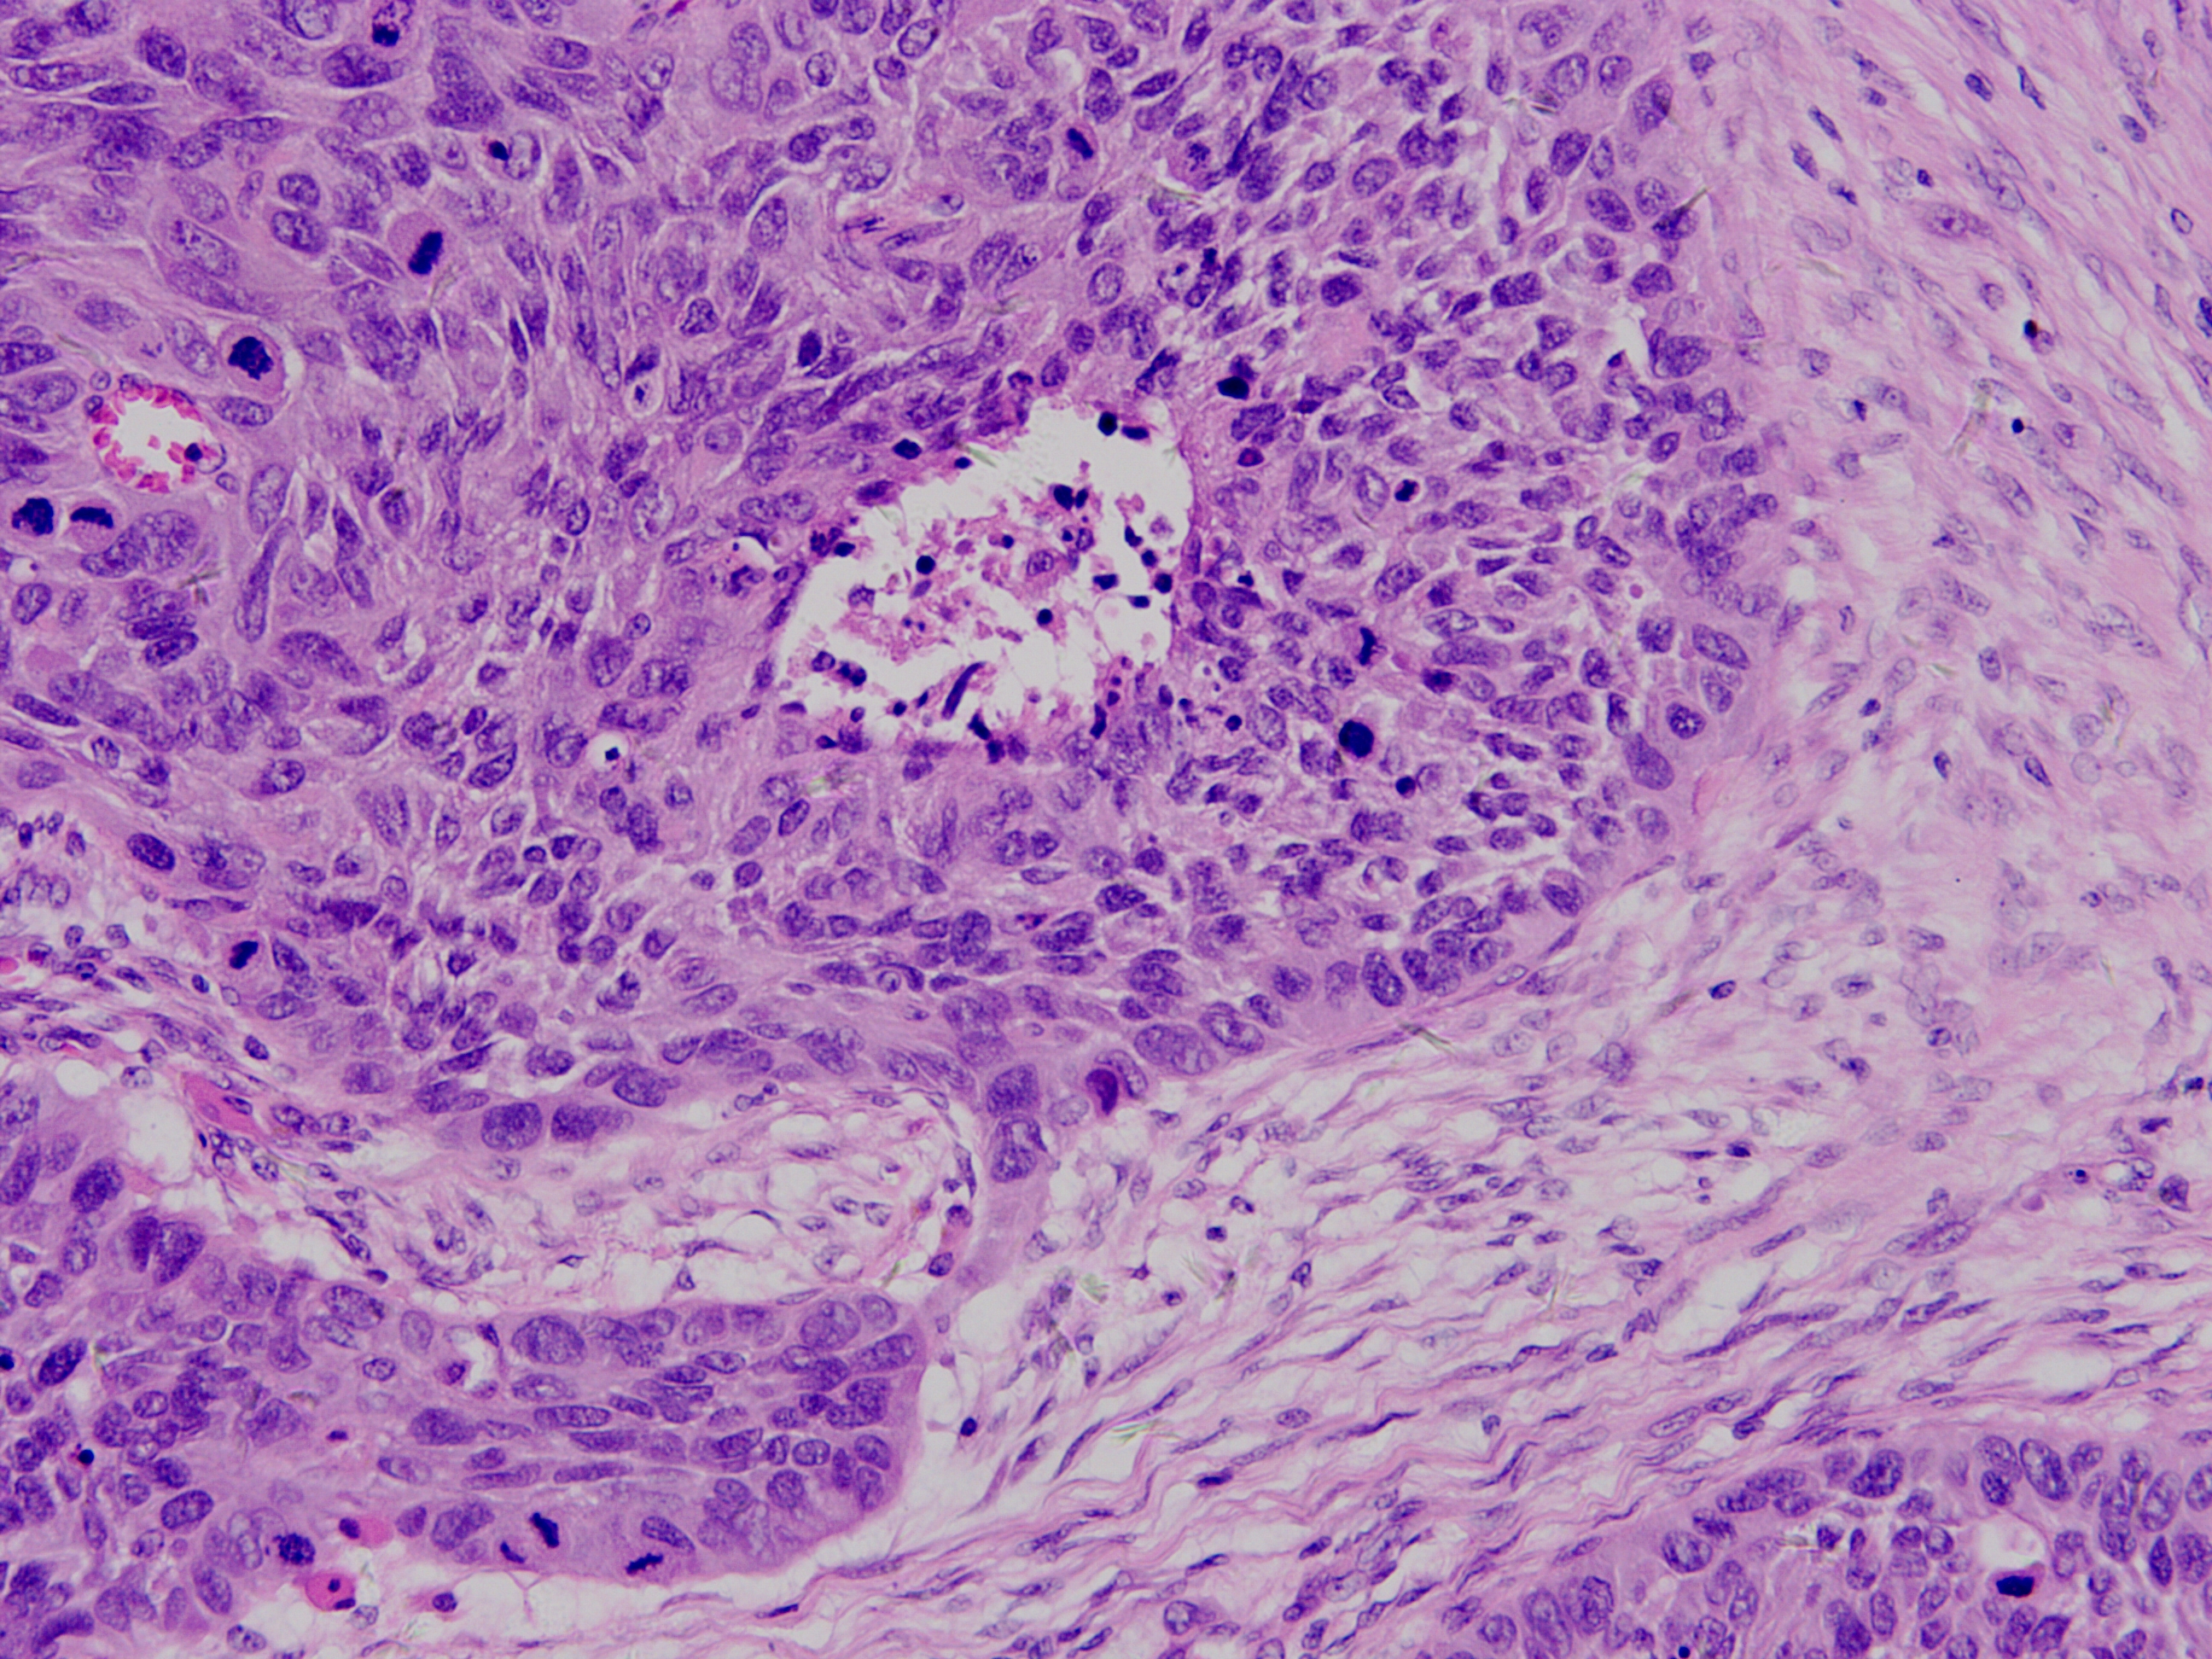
(H&E, ×200)
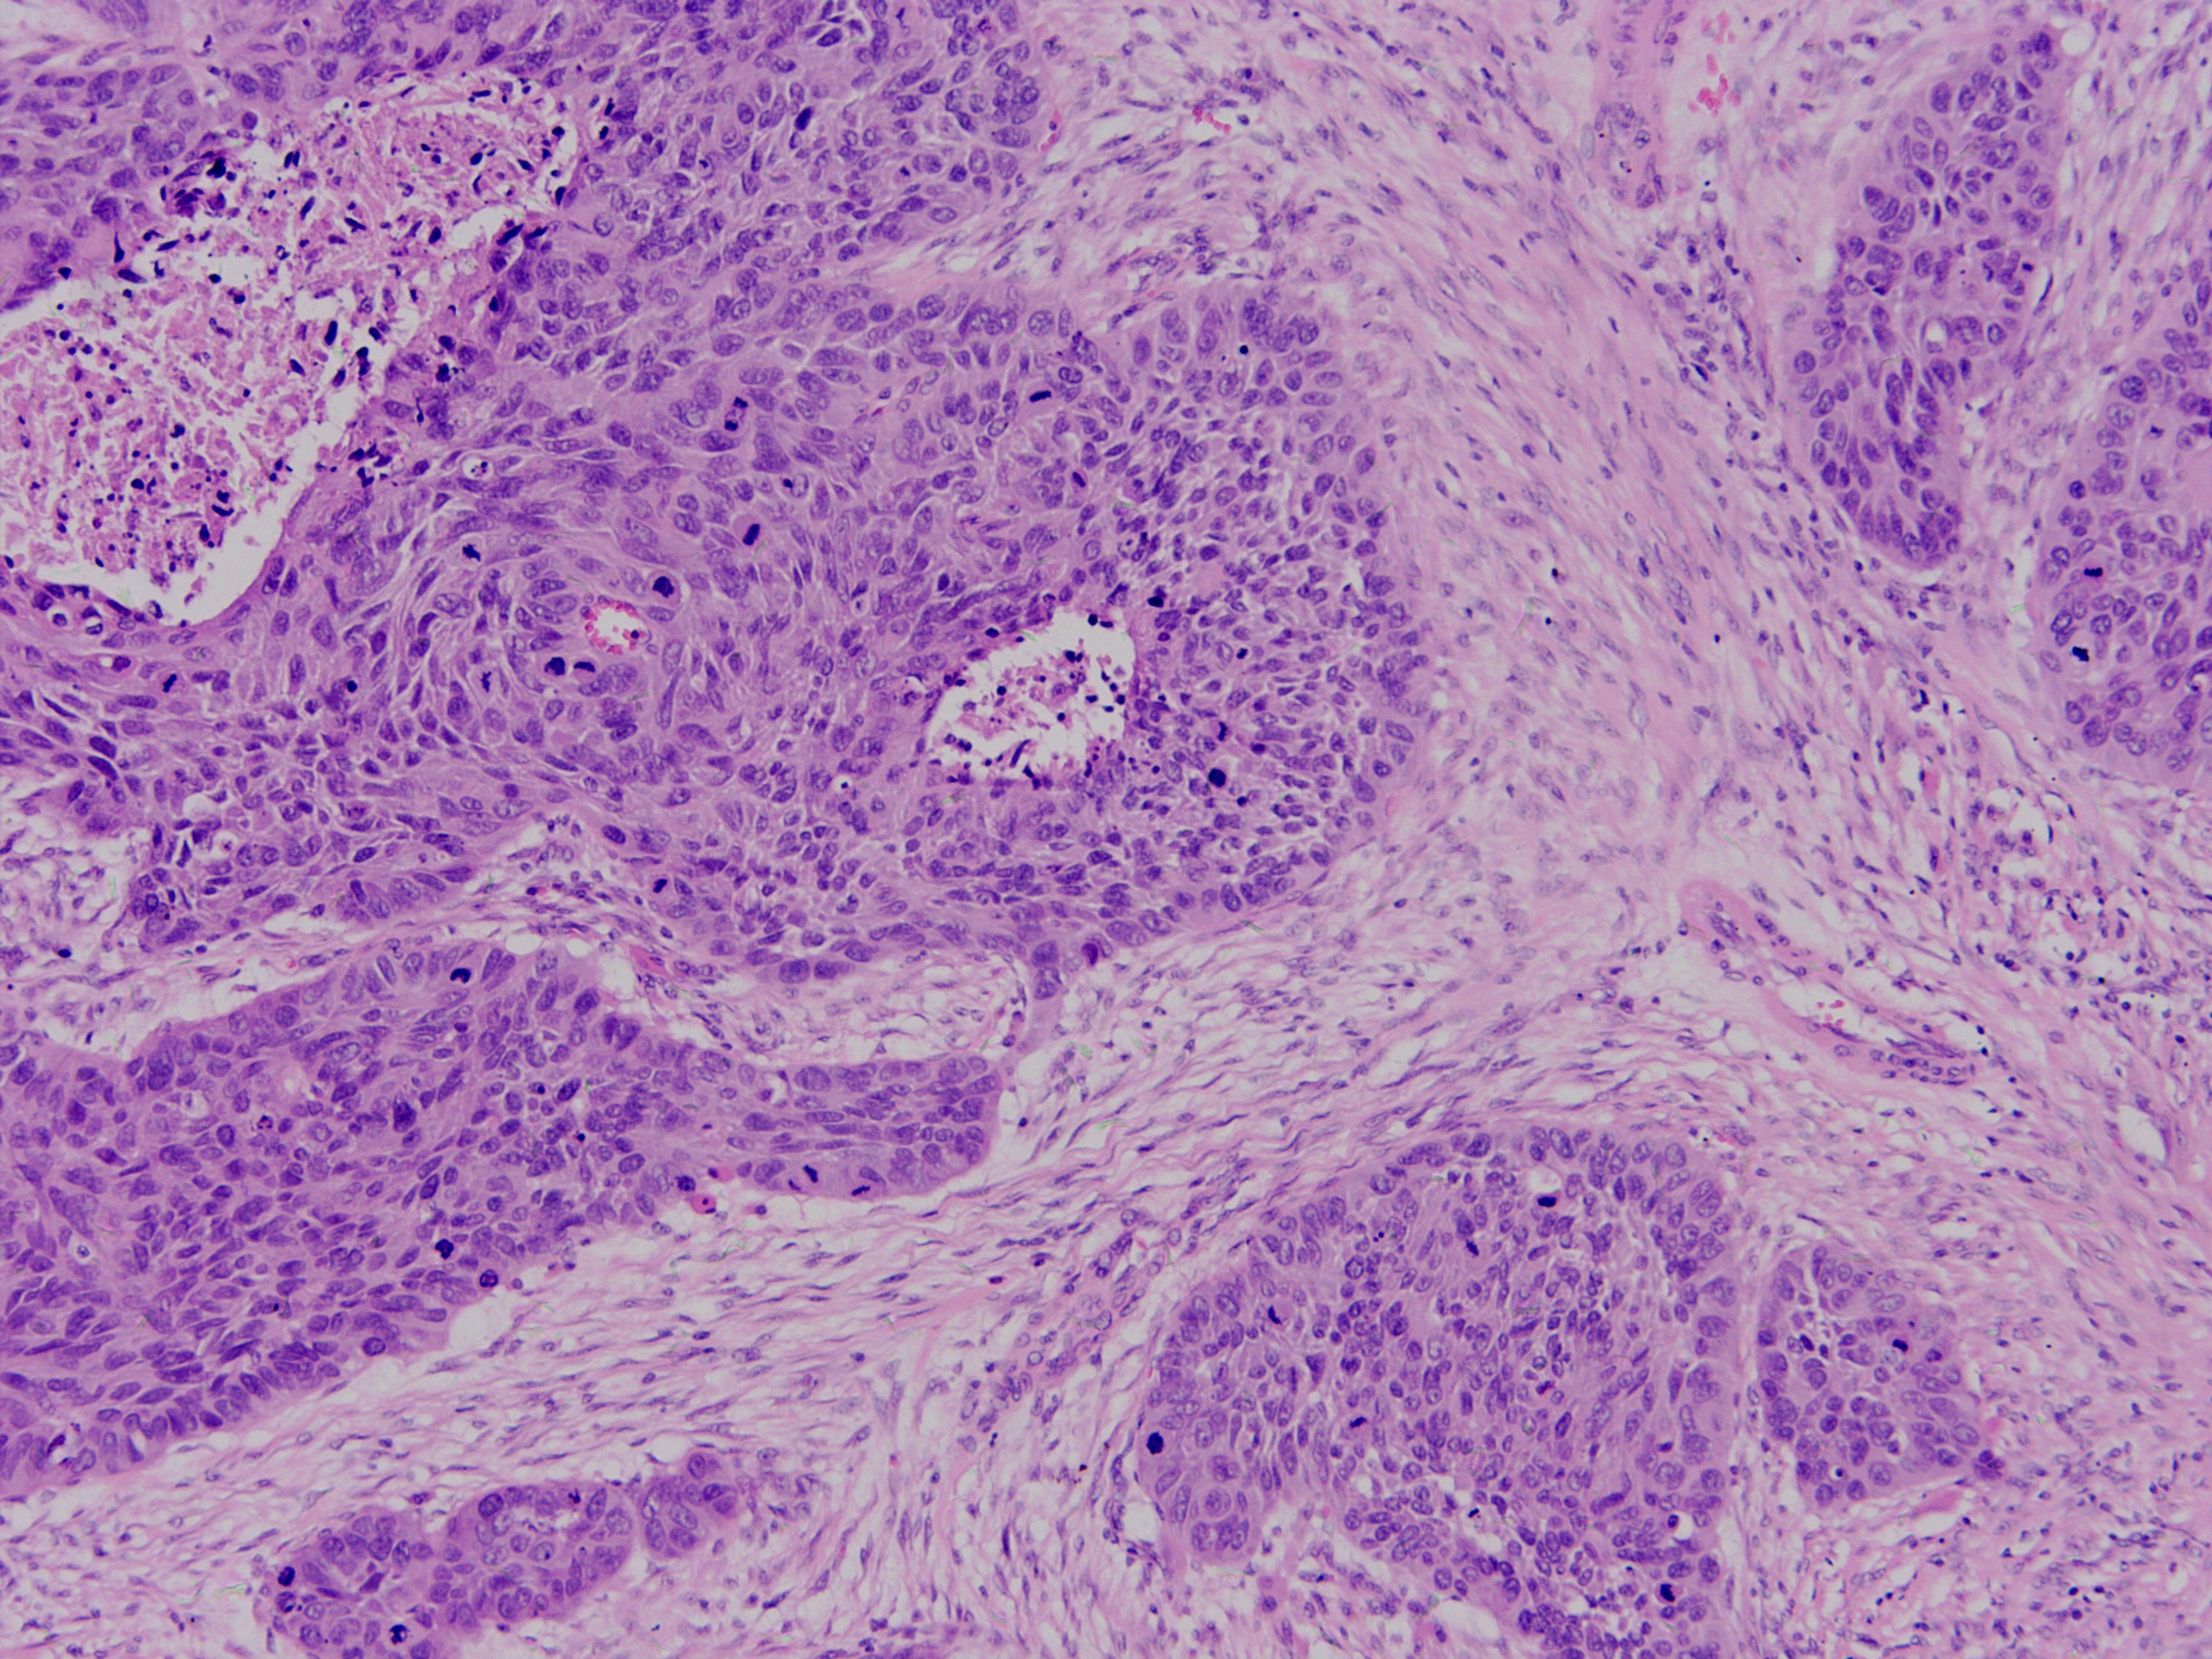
(H&E, ×100)
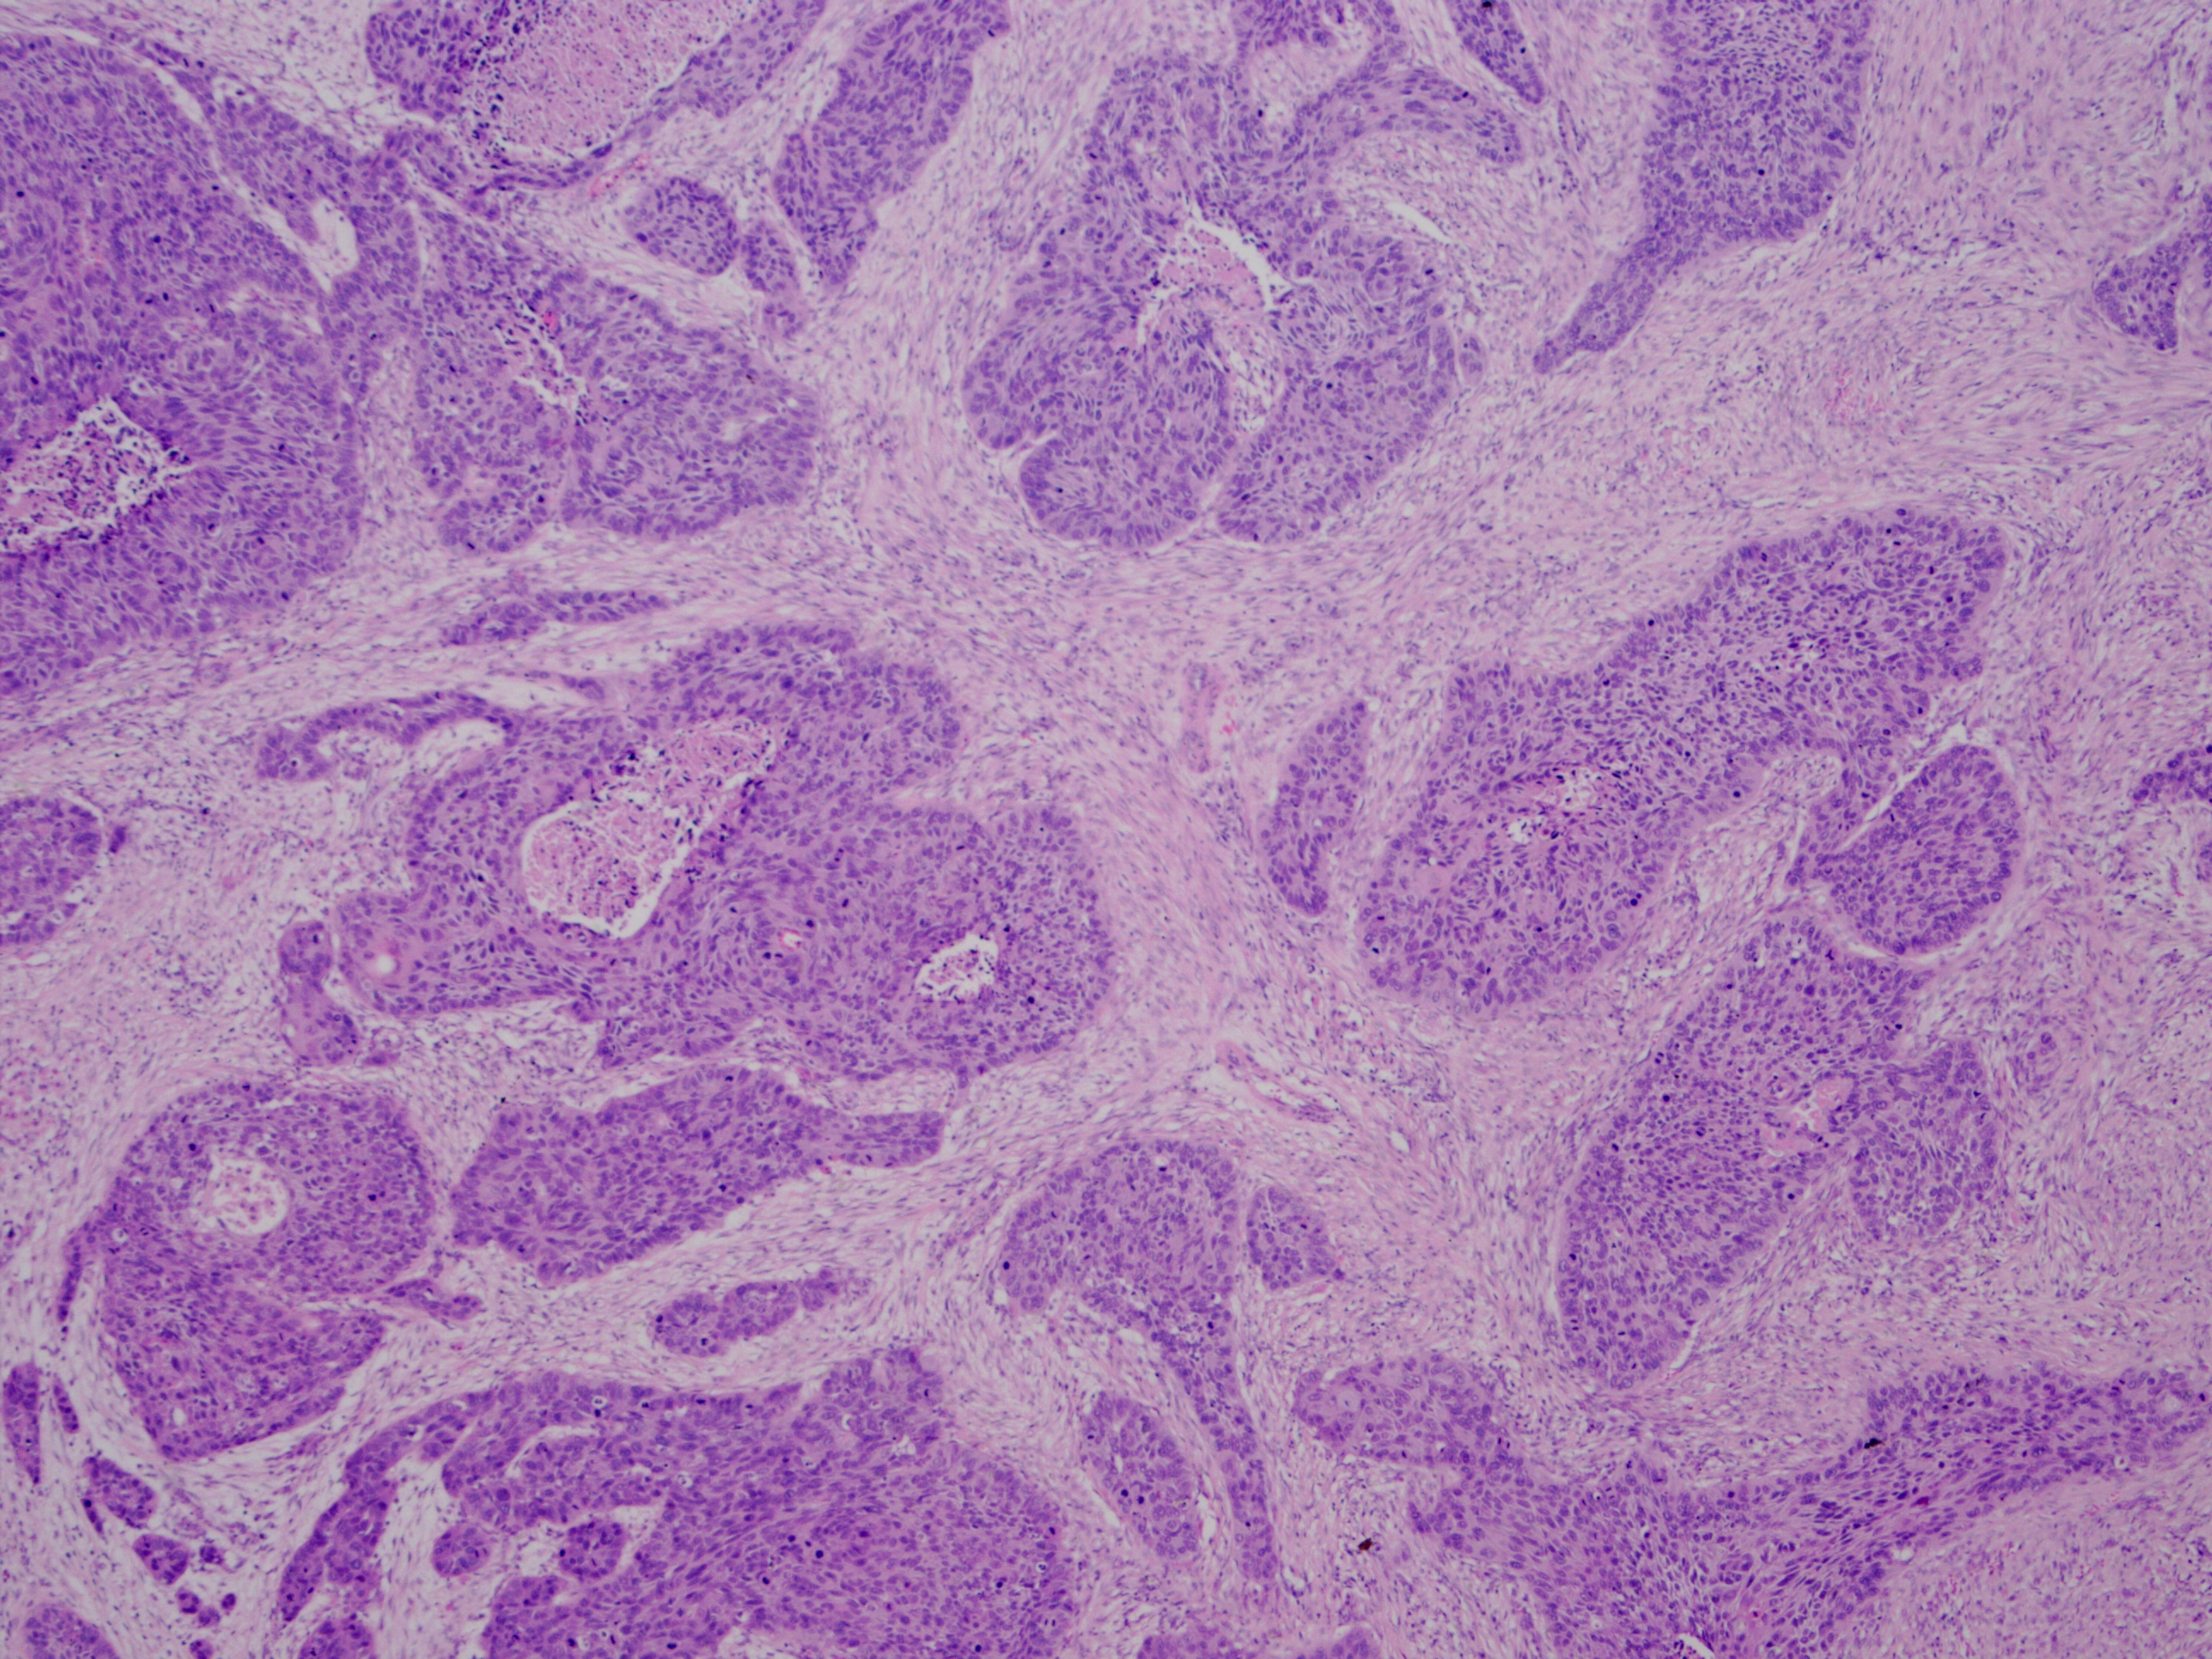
(H&E, ×40)
Three microscope photos: a lesion removed from the tongue, stained with H&E, showing the core of the tumor.
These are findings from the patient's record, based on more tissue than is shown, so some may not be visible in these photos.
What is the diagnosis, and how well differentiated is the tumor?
Poorly differentiated squamous cell carcinoma of the tongue.
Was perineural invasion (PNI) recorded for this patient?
Yes, this was recorded.
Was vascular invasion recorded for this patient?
No, none was recorded.
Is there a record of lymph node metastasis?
Yes.
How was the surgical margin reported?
Negative.